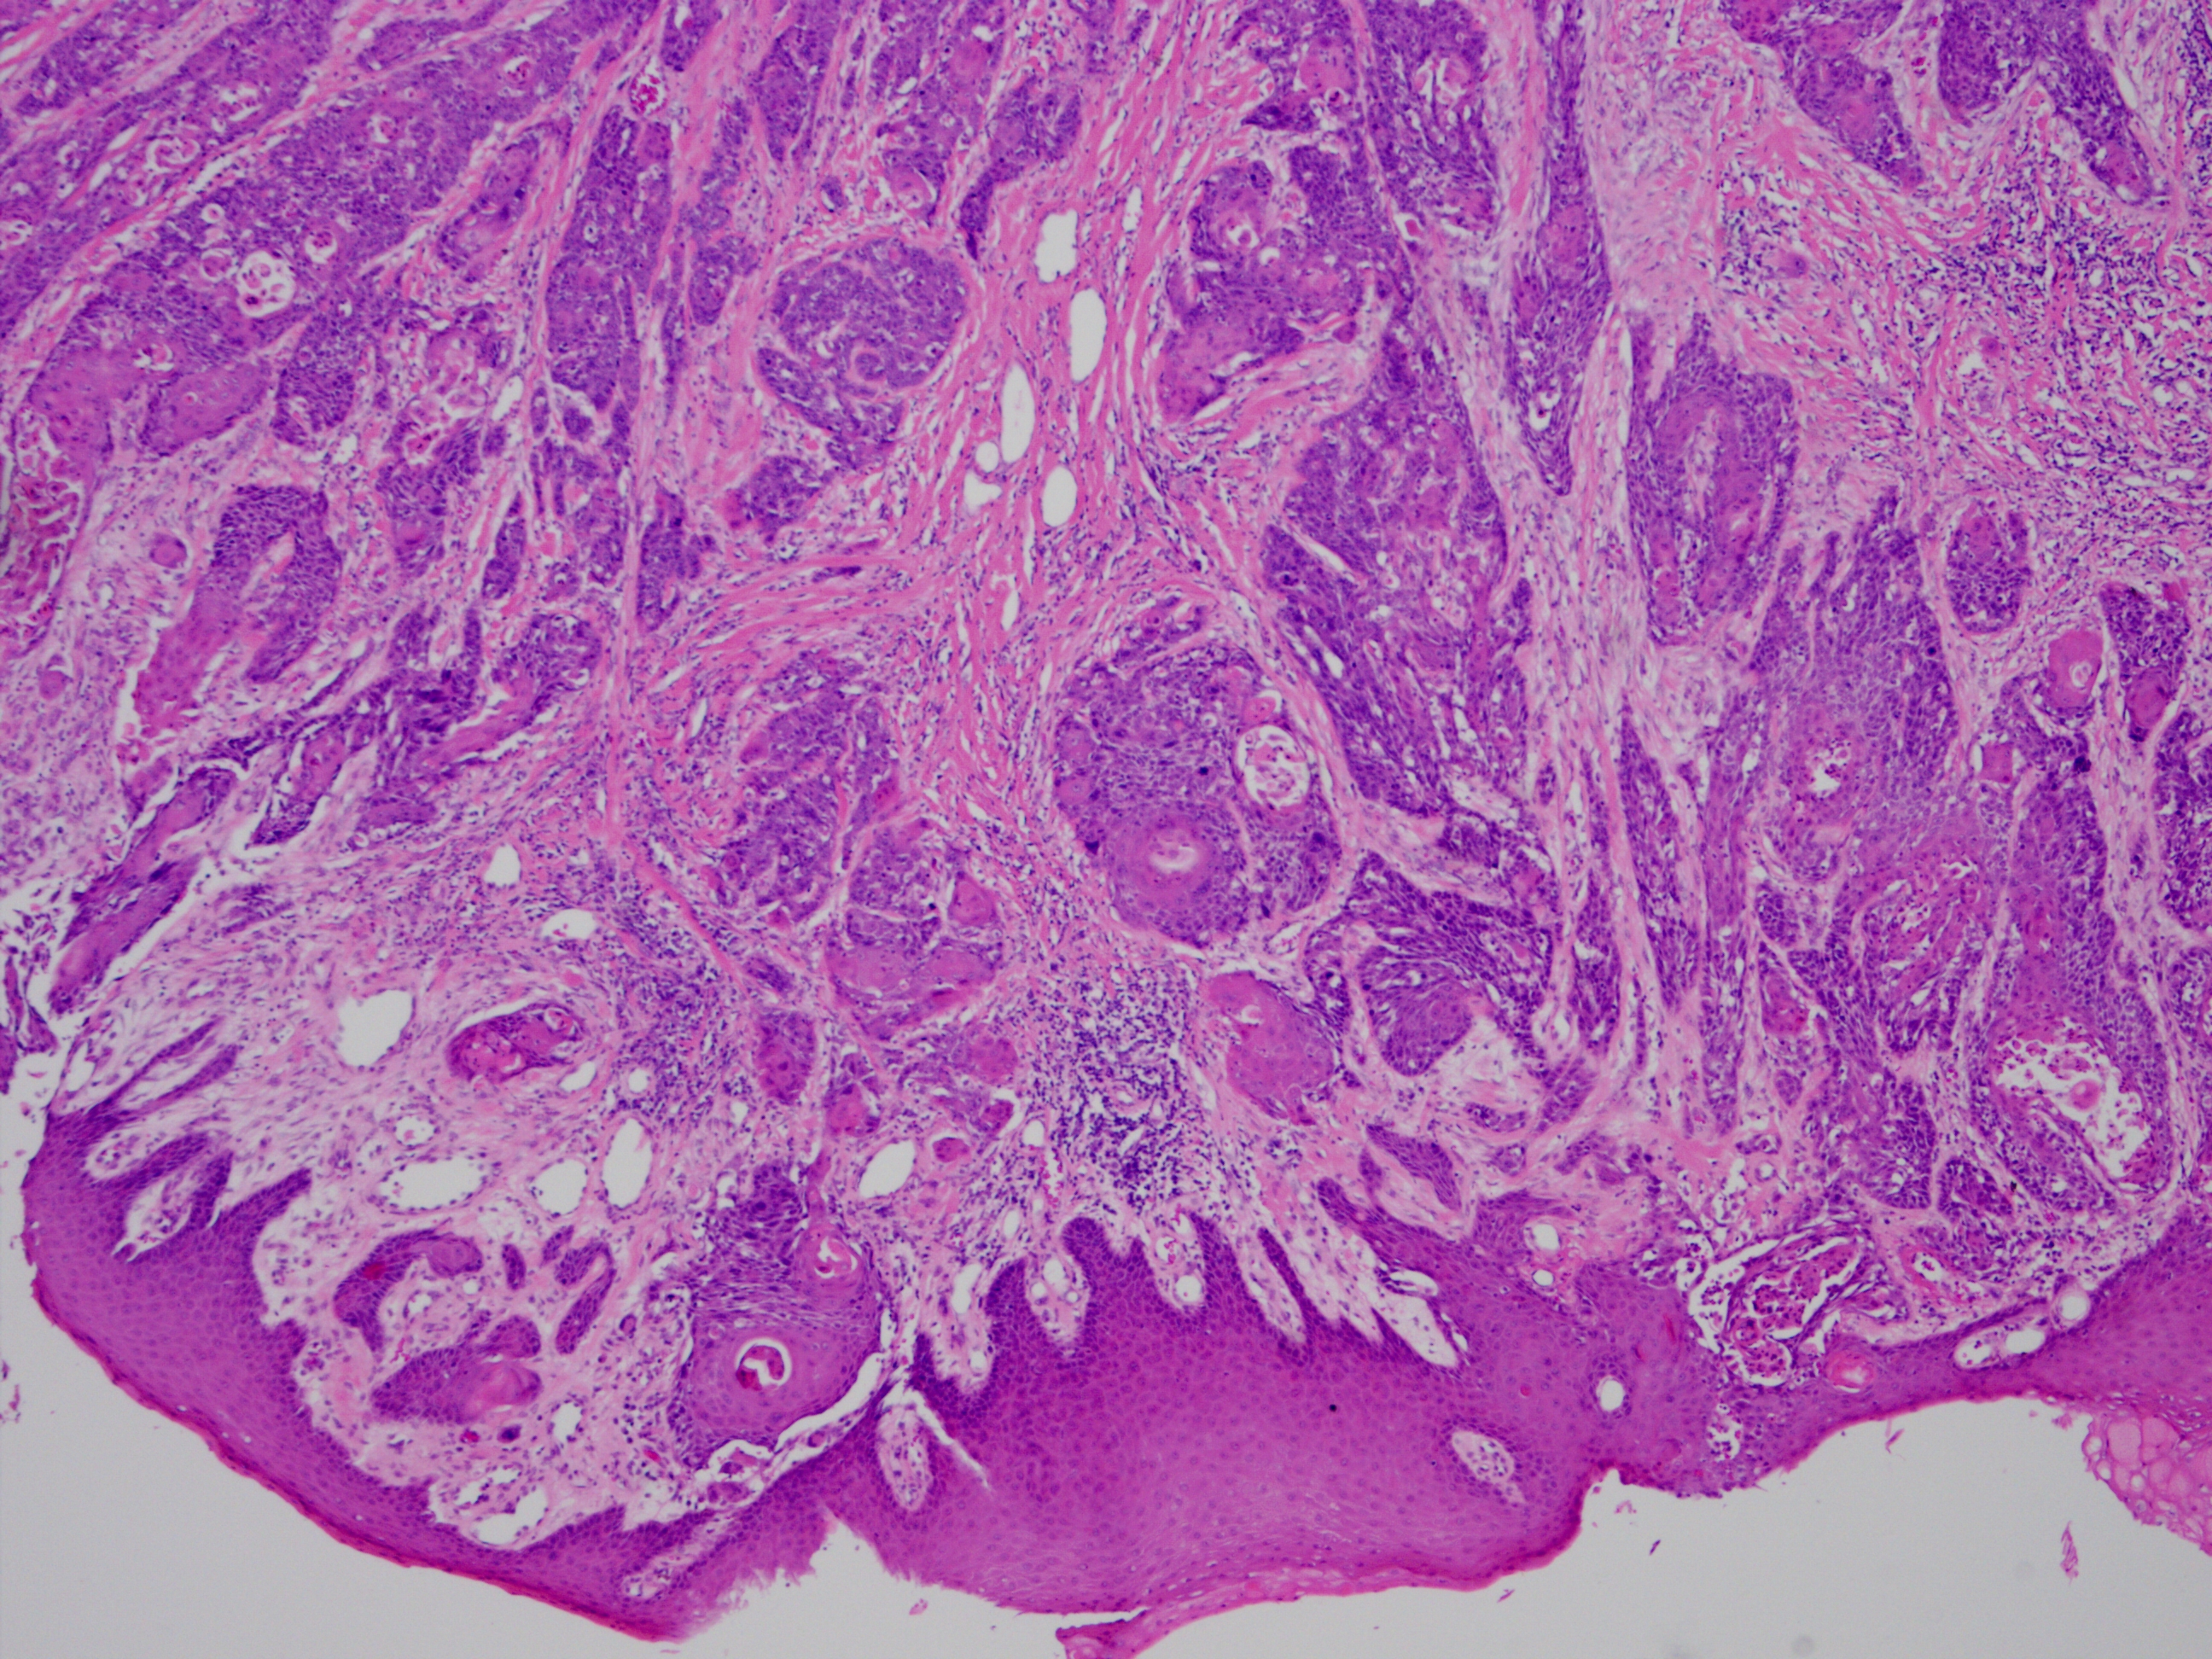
View 1: ×40.
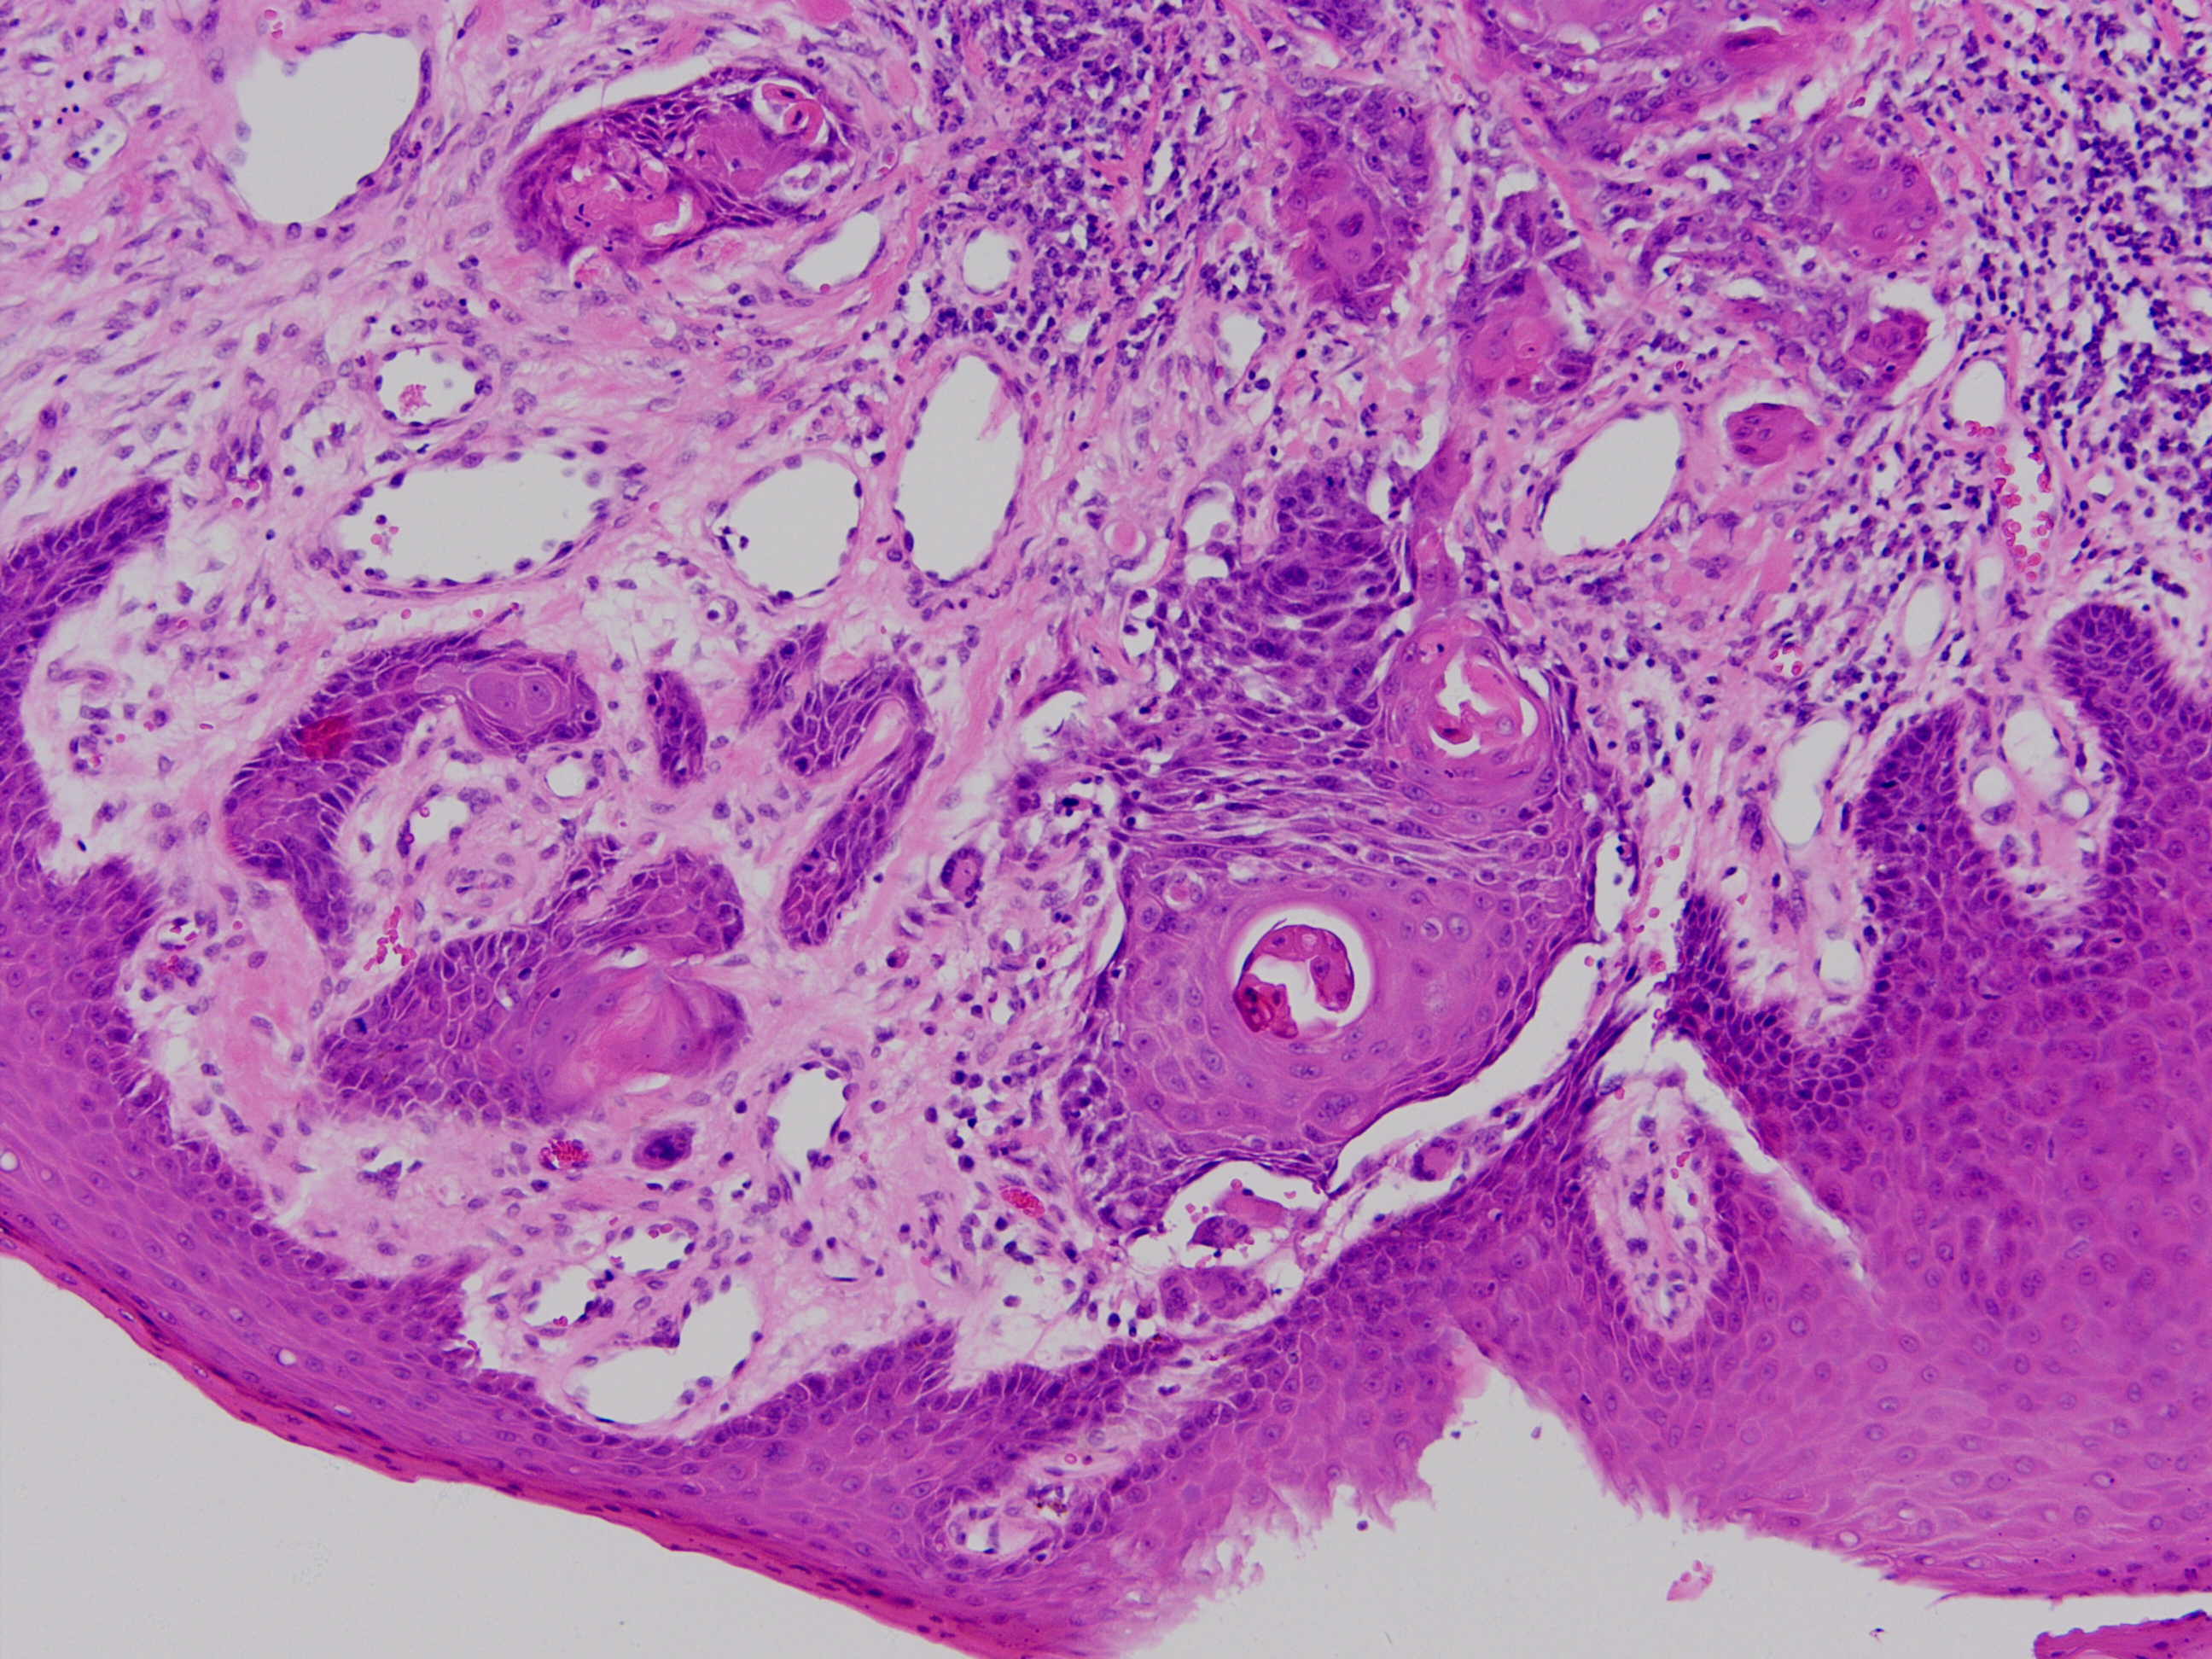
View 2: ×100.
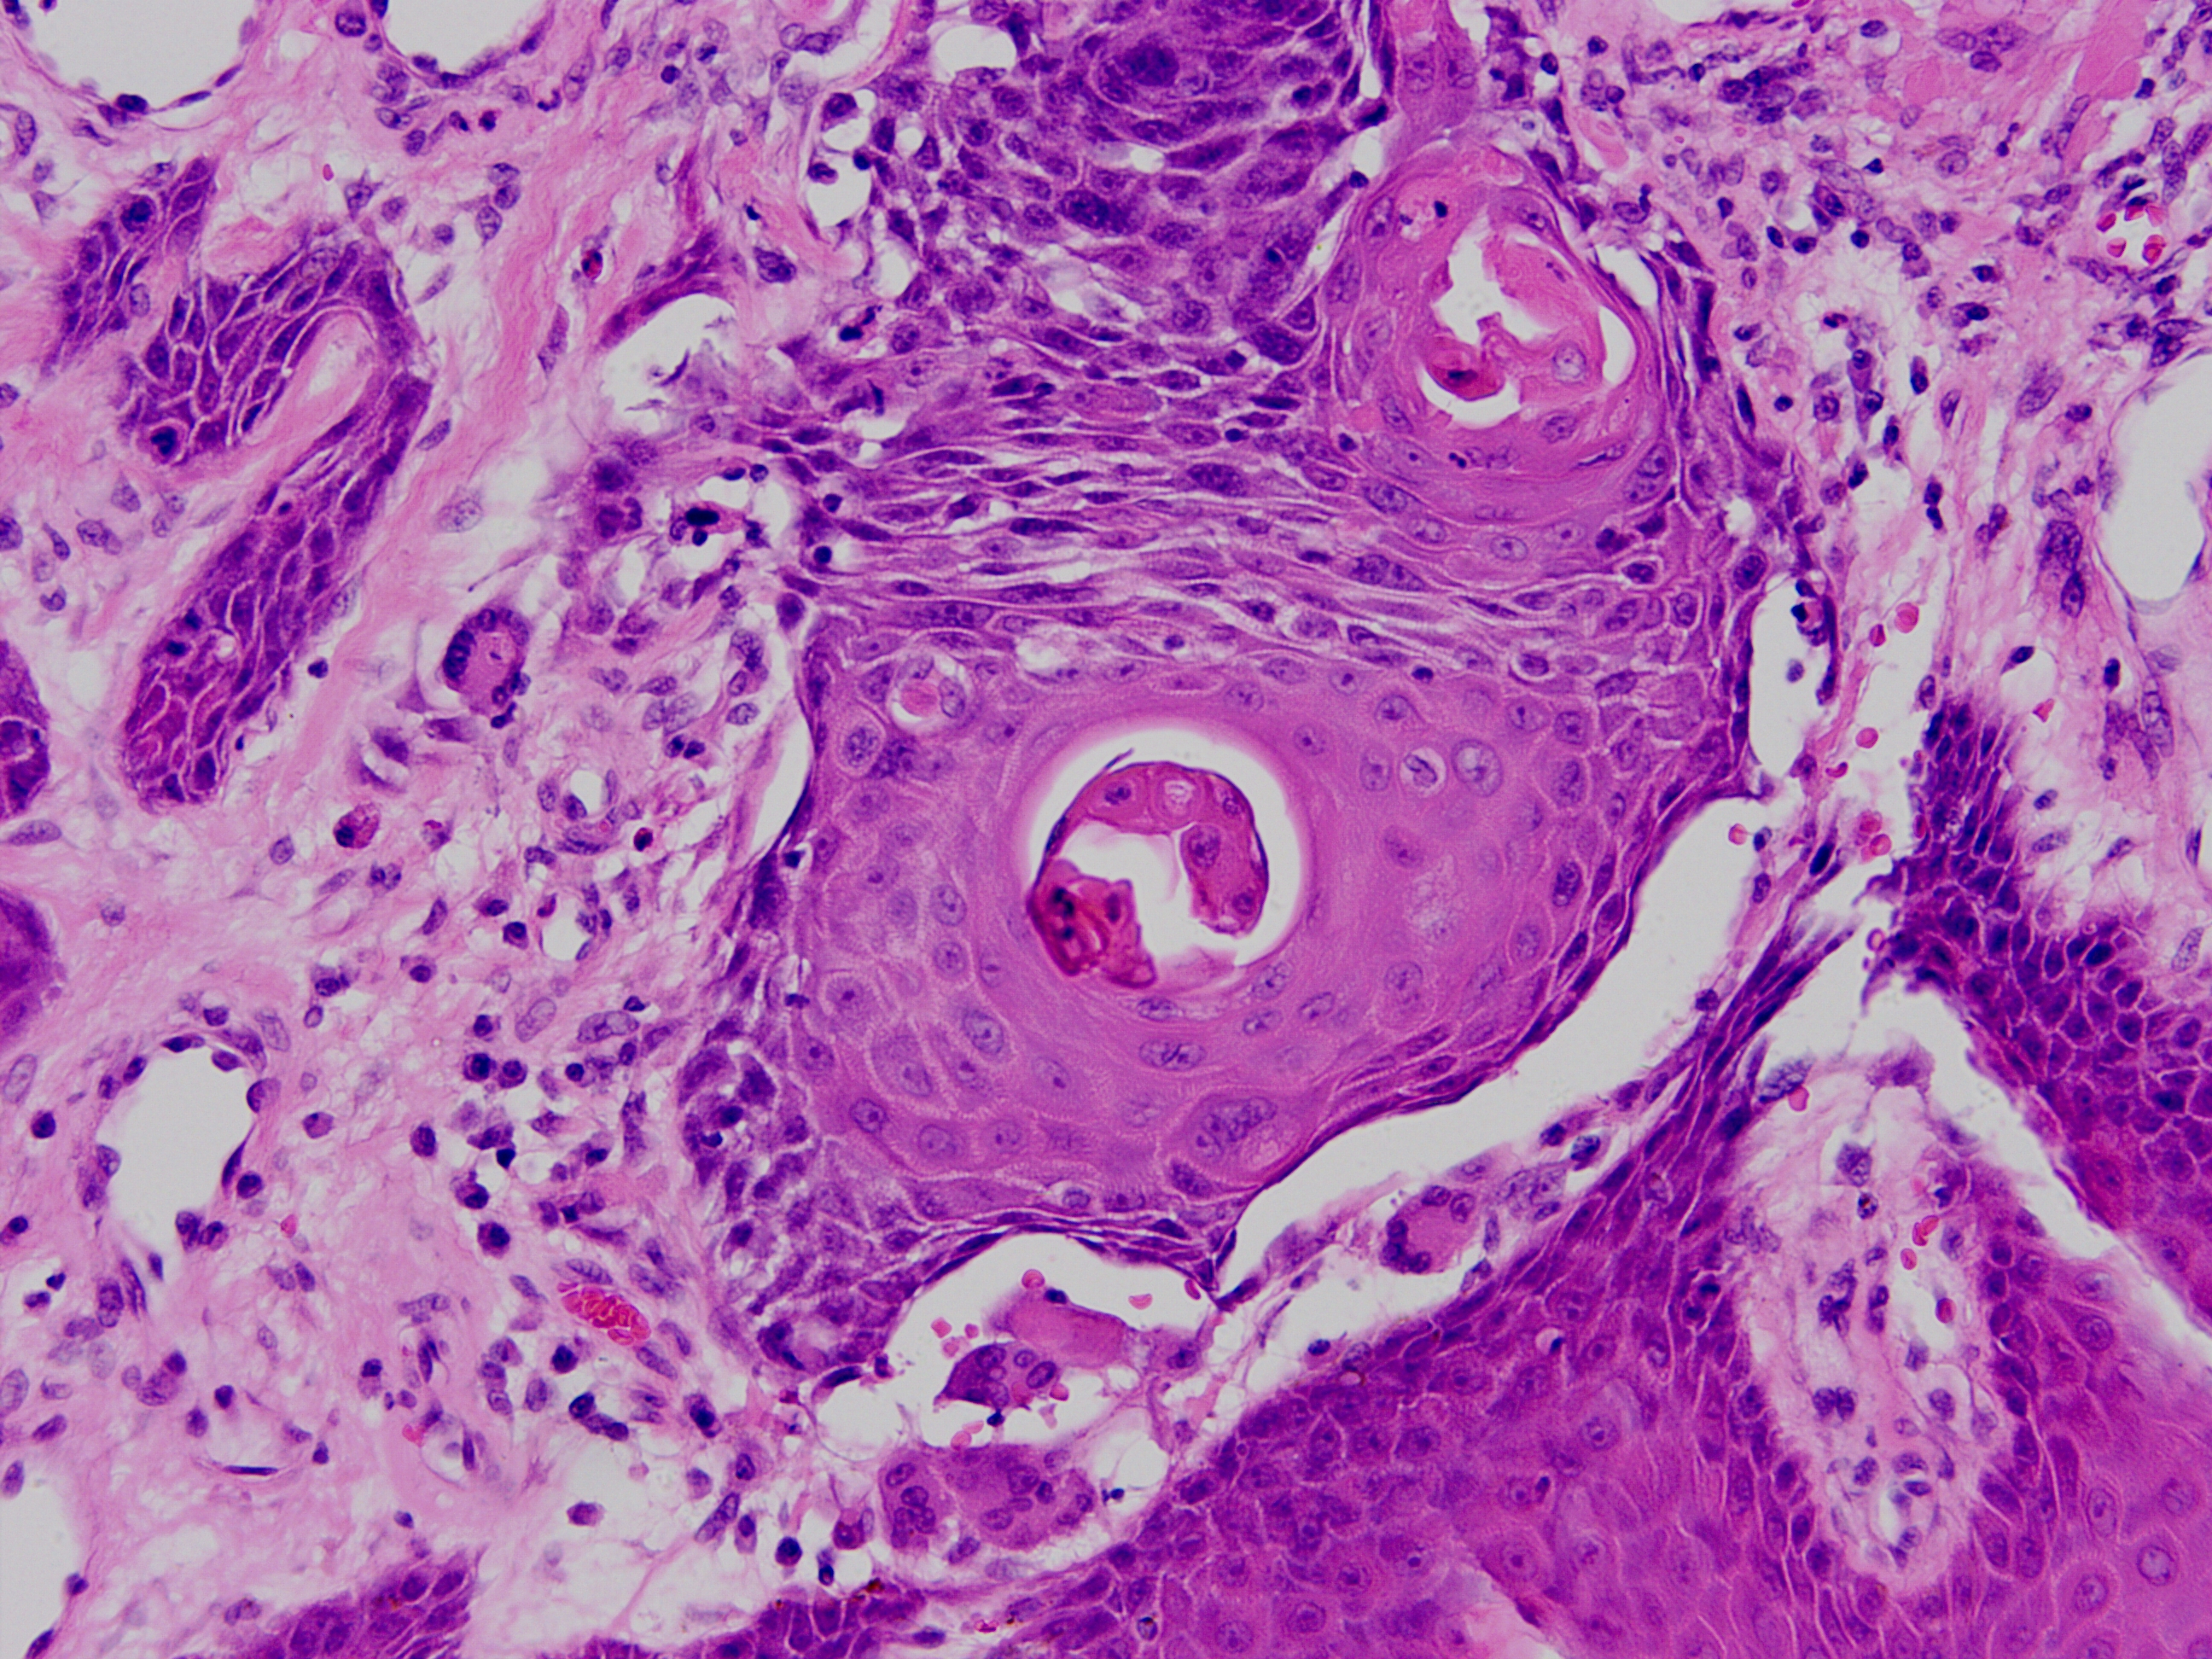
View 3: ×200.
Light microscopy, hematoxylin and eosin stain, tissue from the gingiva or jaw. In view is the lesion.
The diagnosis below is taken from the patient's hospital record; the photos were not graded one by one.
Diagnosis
Squamous cell carcinoma, moderately differentiated.